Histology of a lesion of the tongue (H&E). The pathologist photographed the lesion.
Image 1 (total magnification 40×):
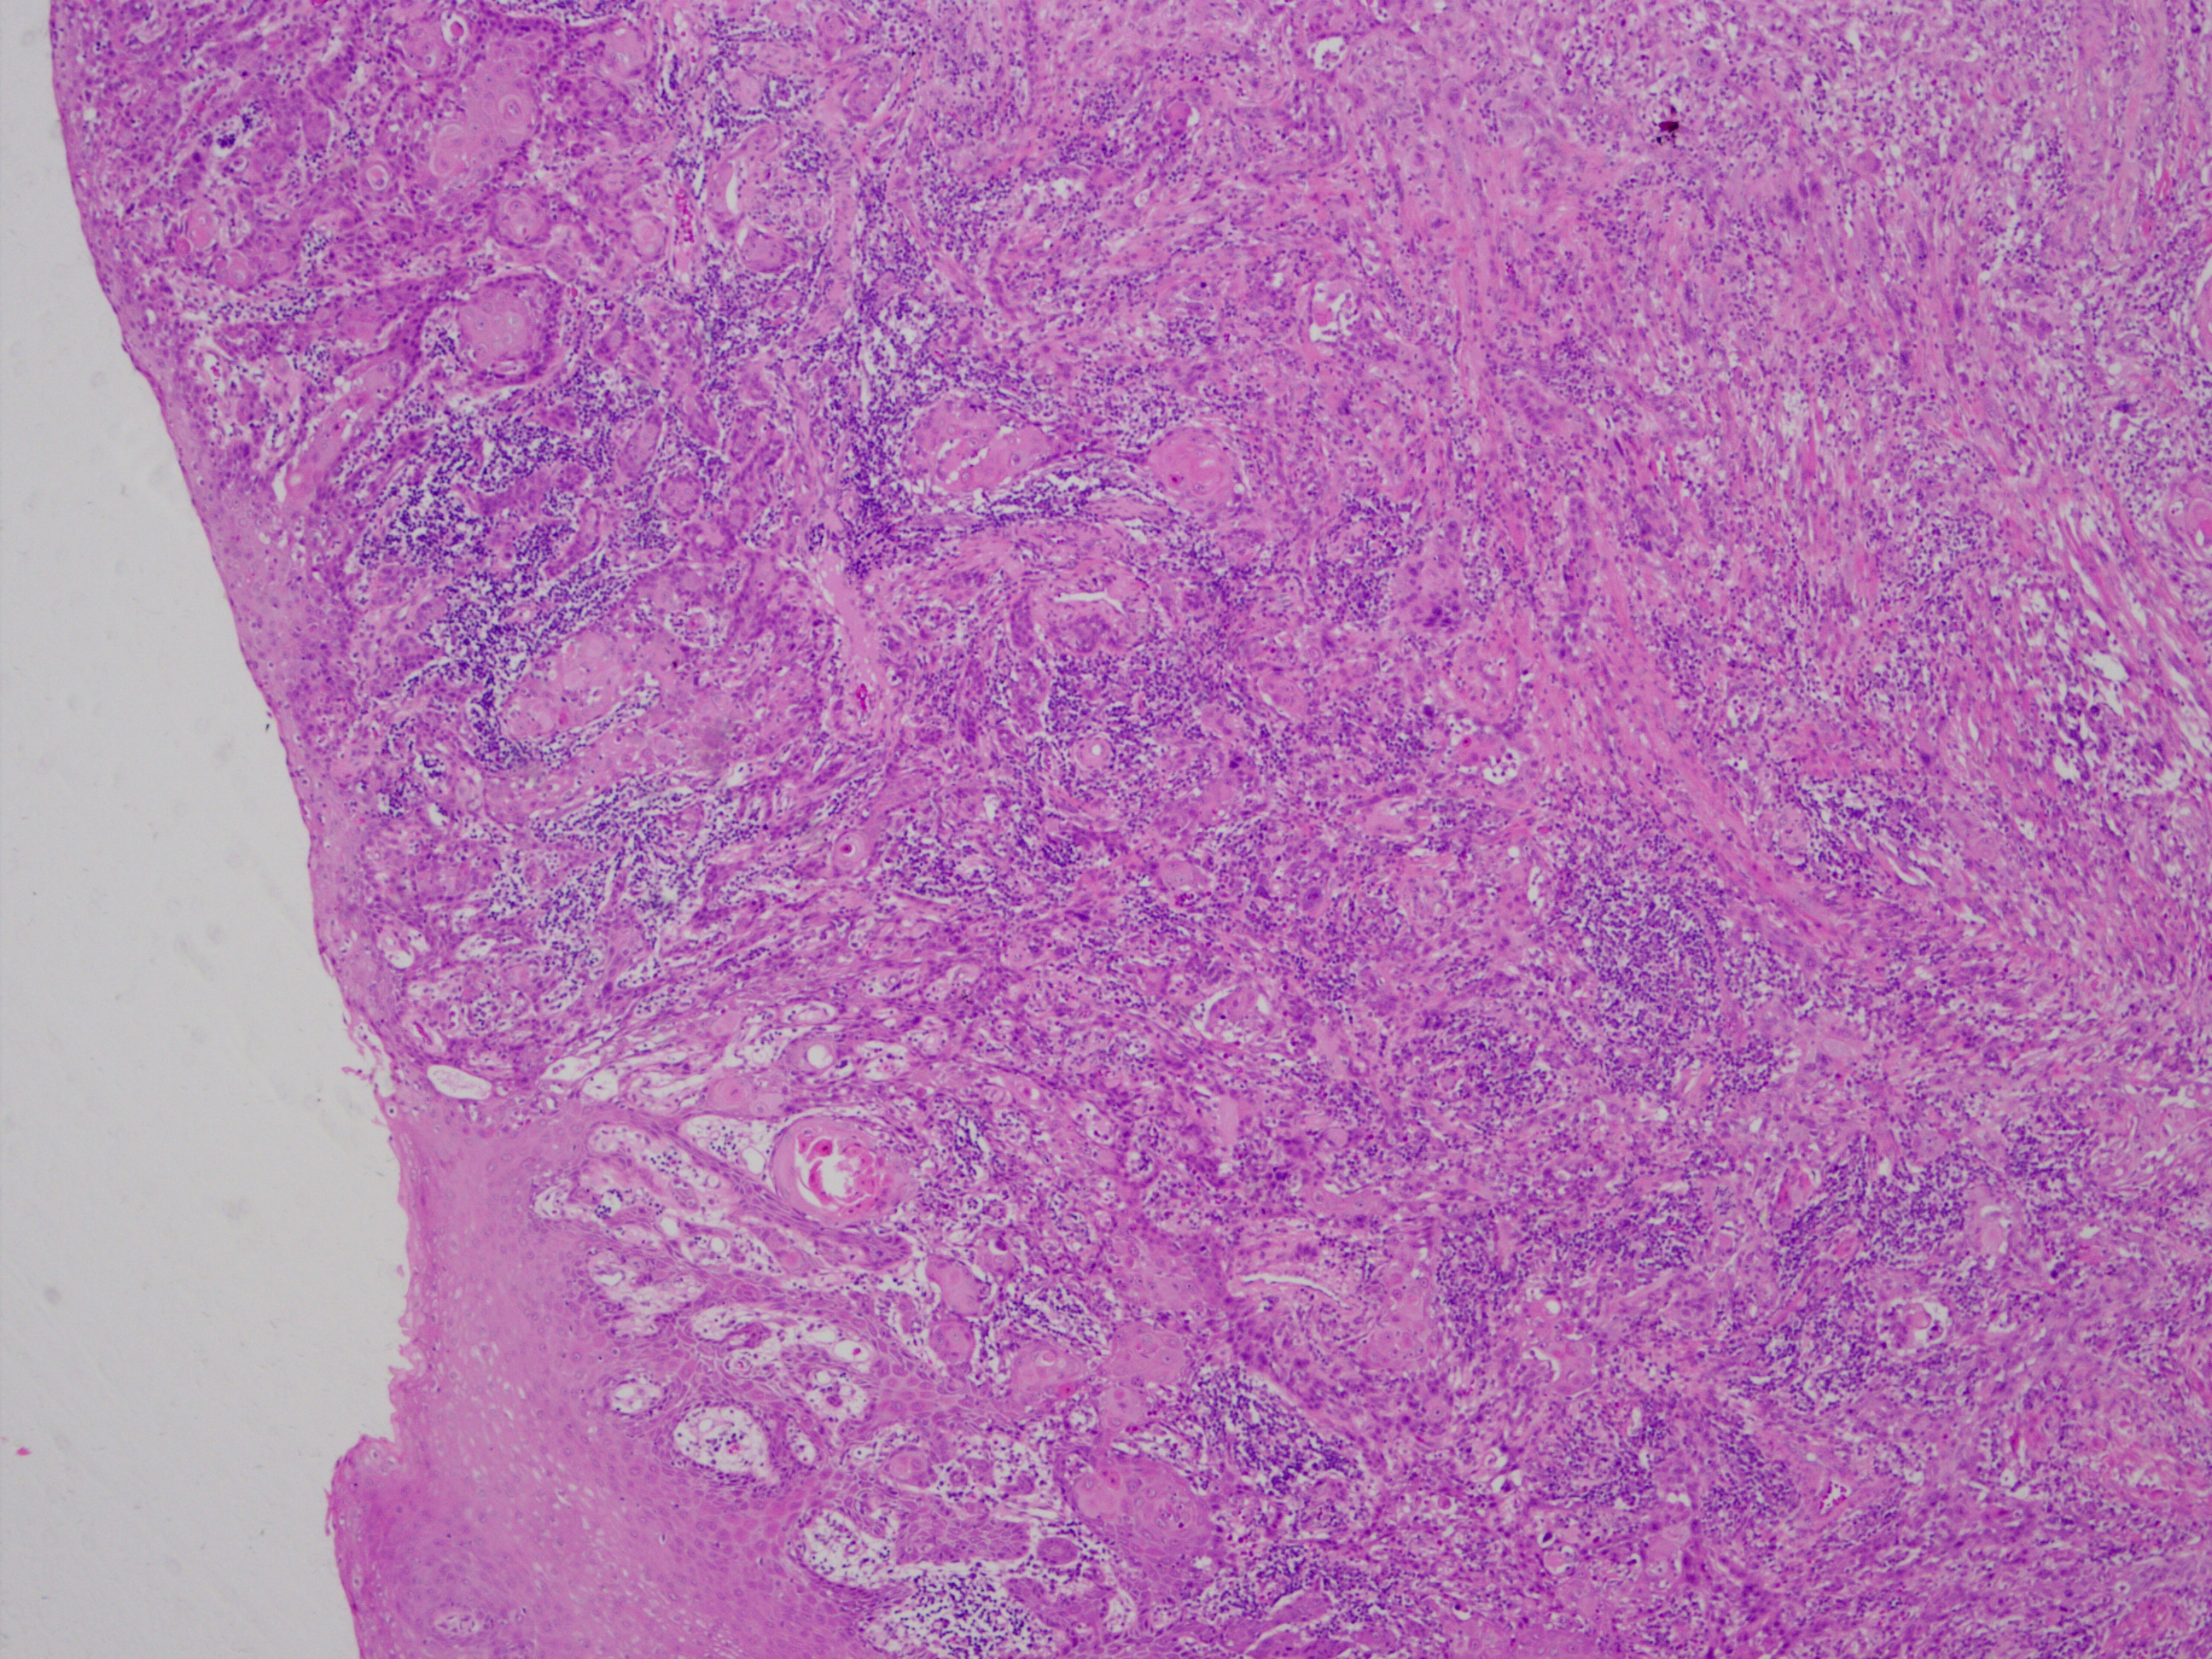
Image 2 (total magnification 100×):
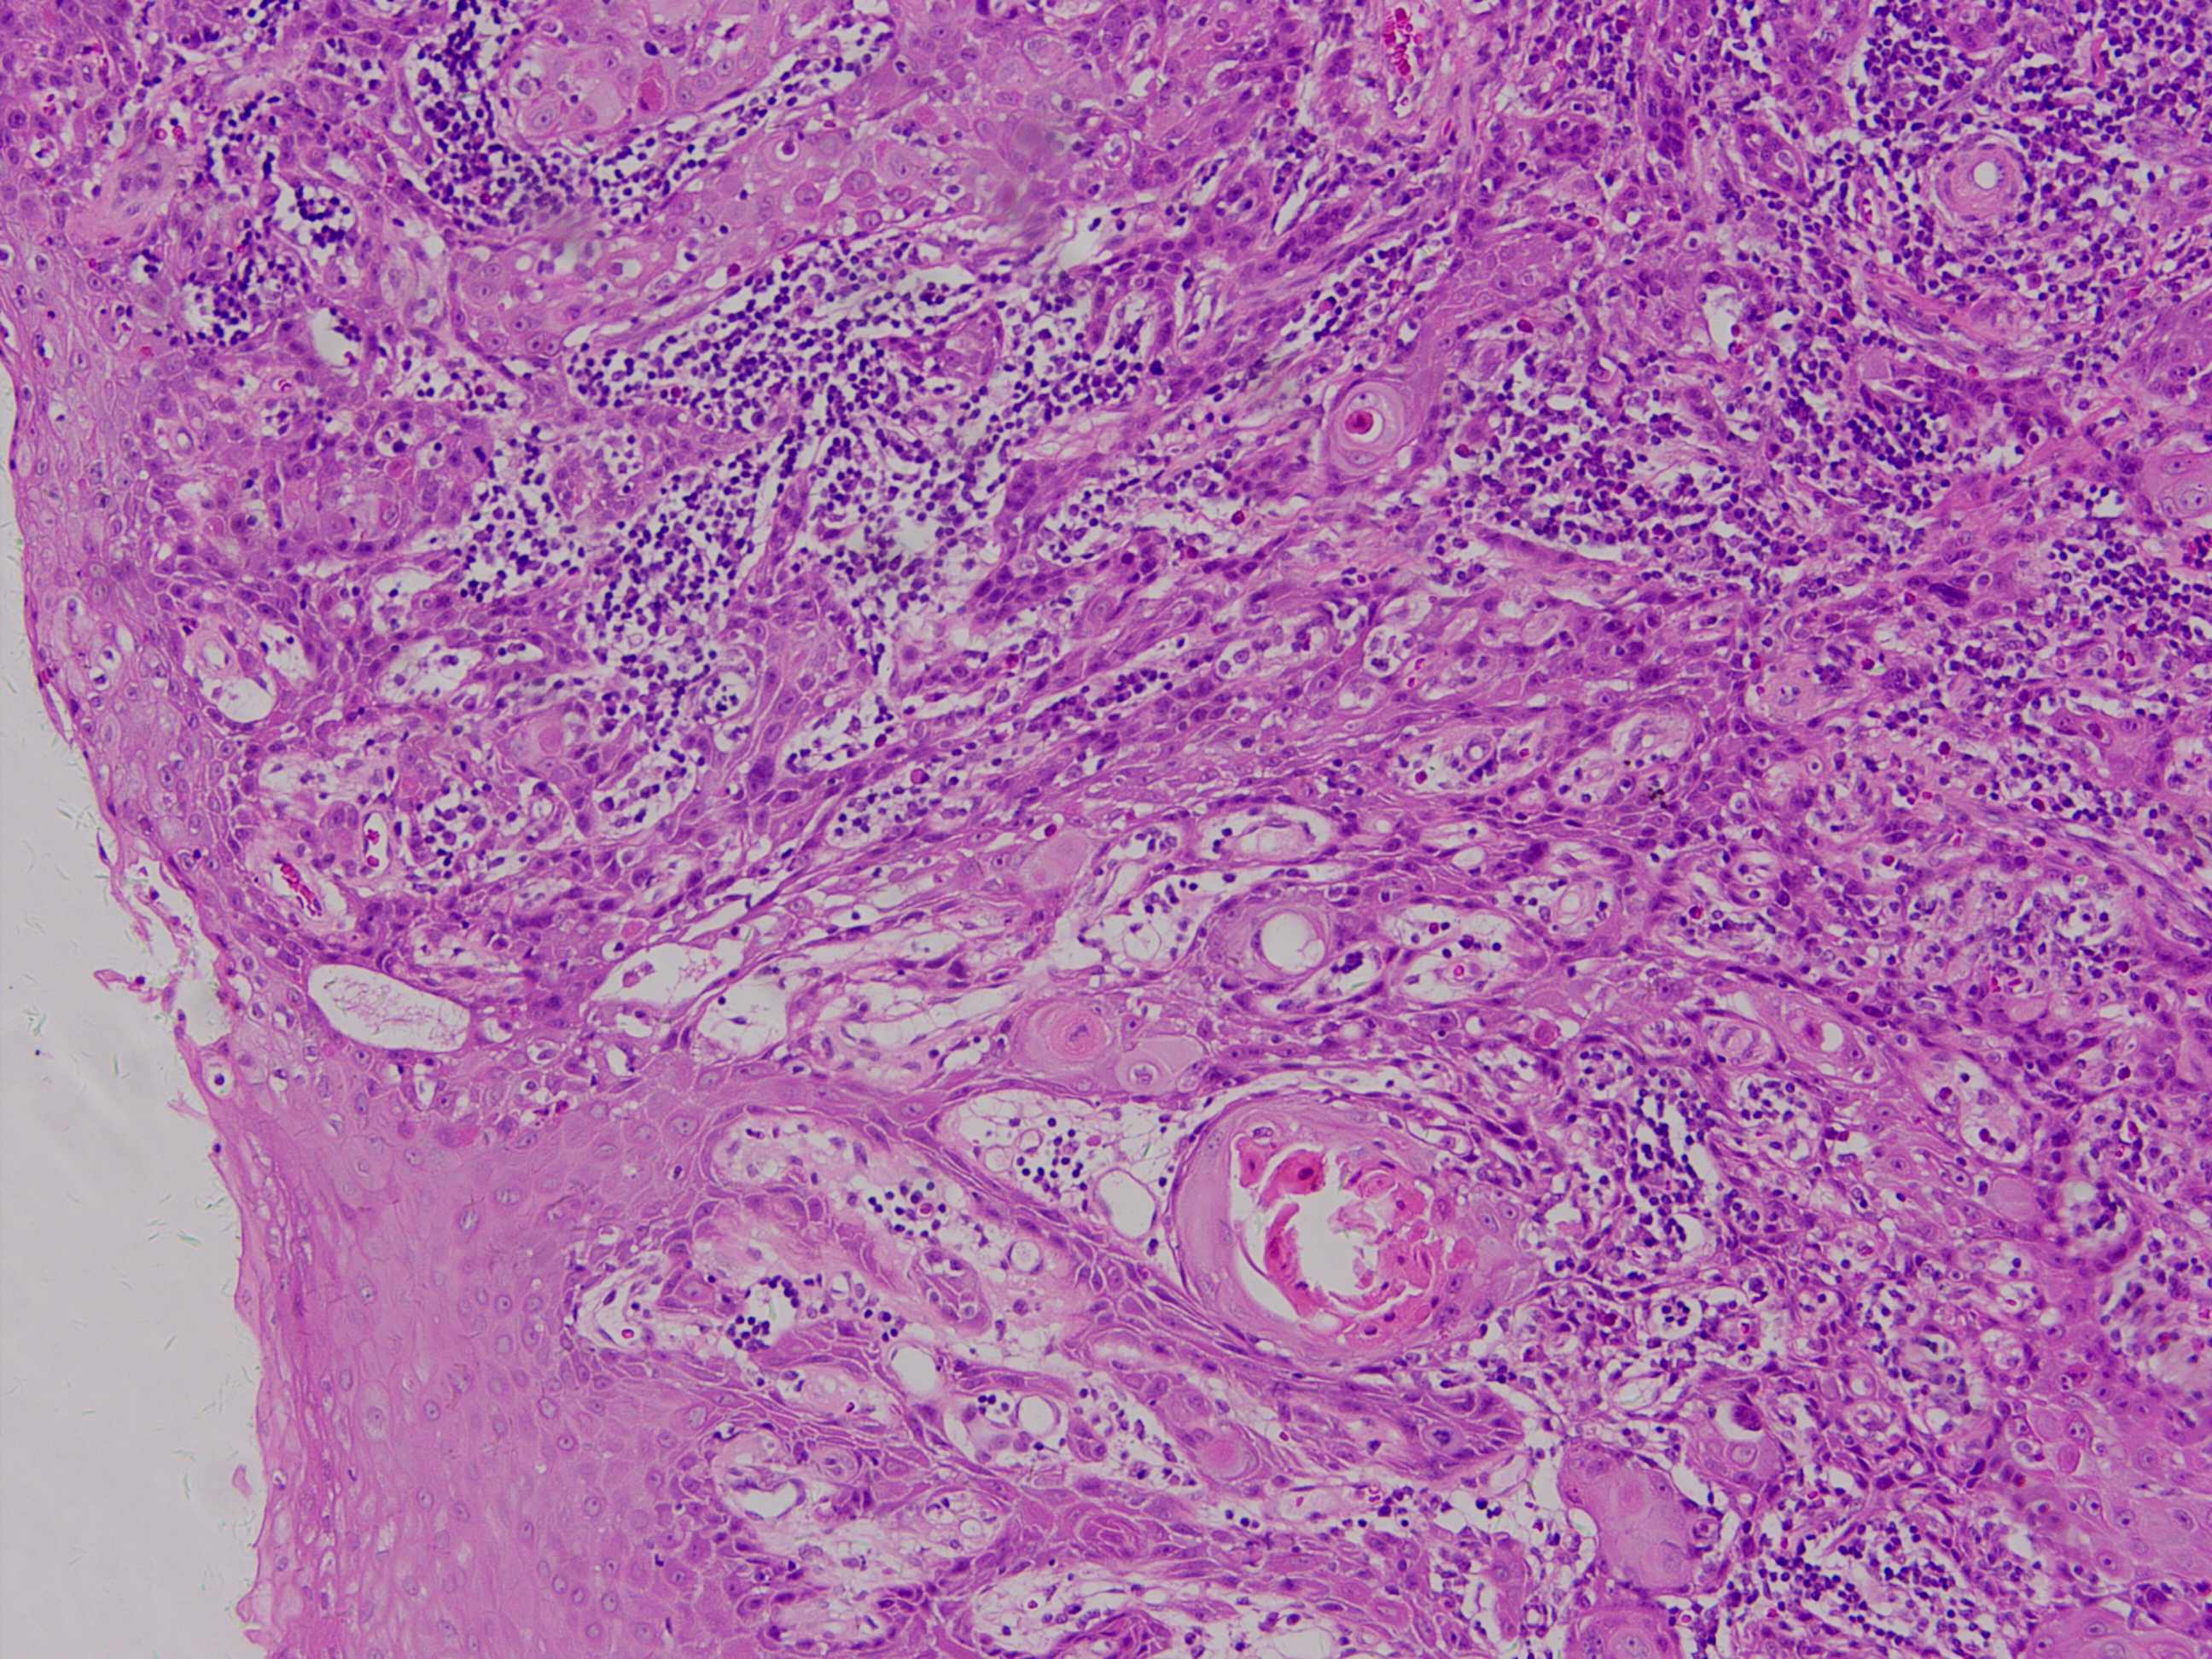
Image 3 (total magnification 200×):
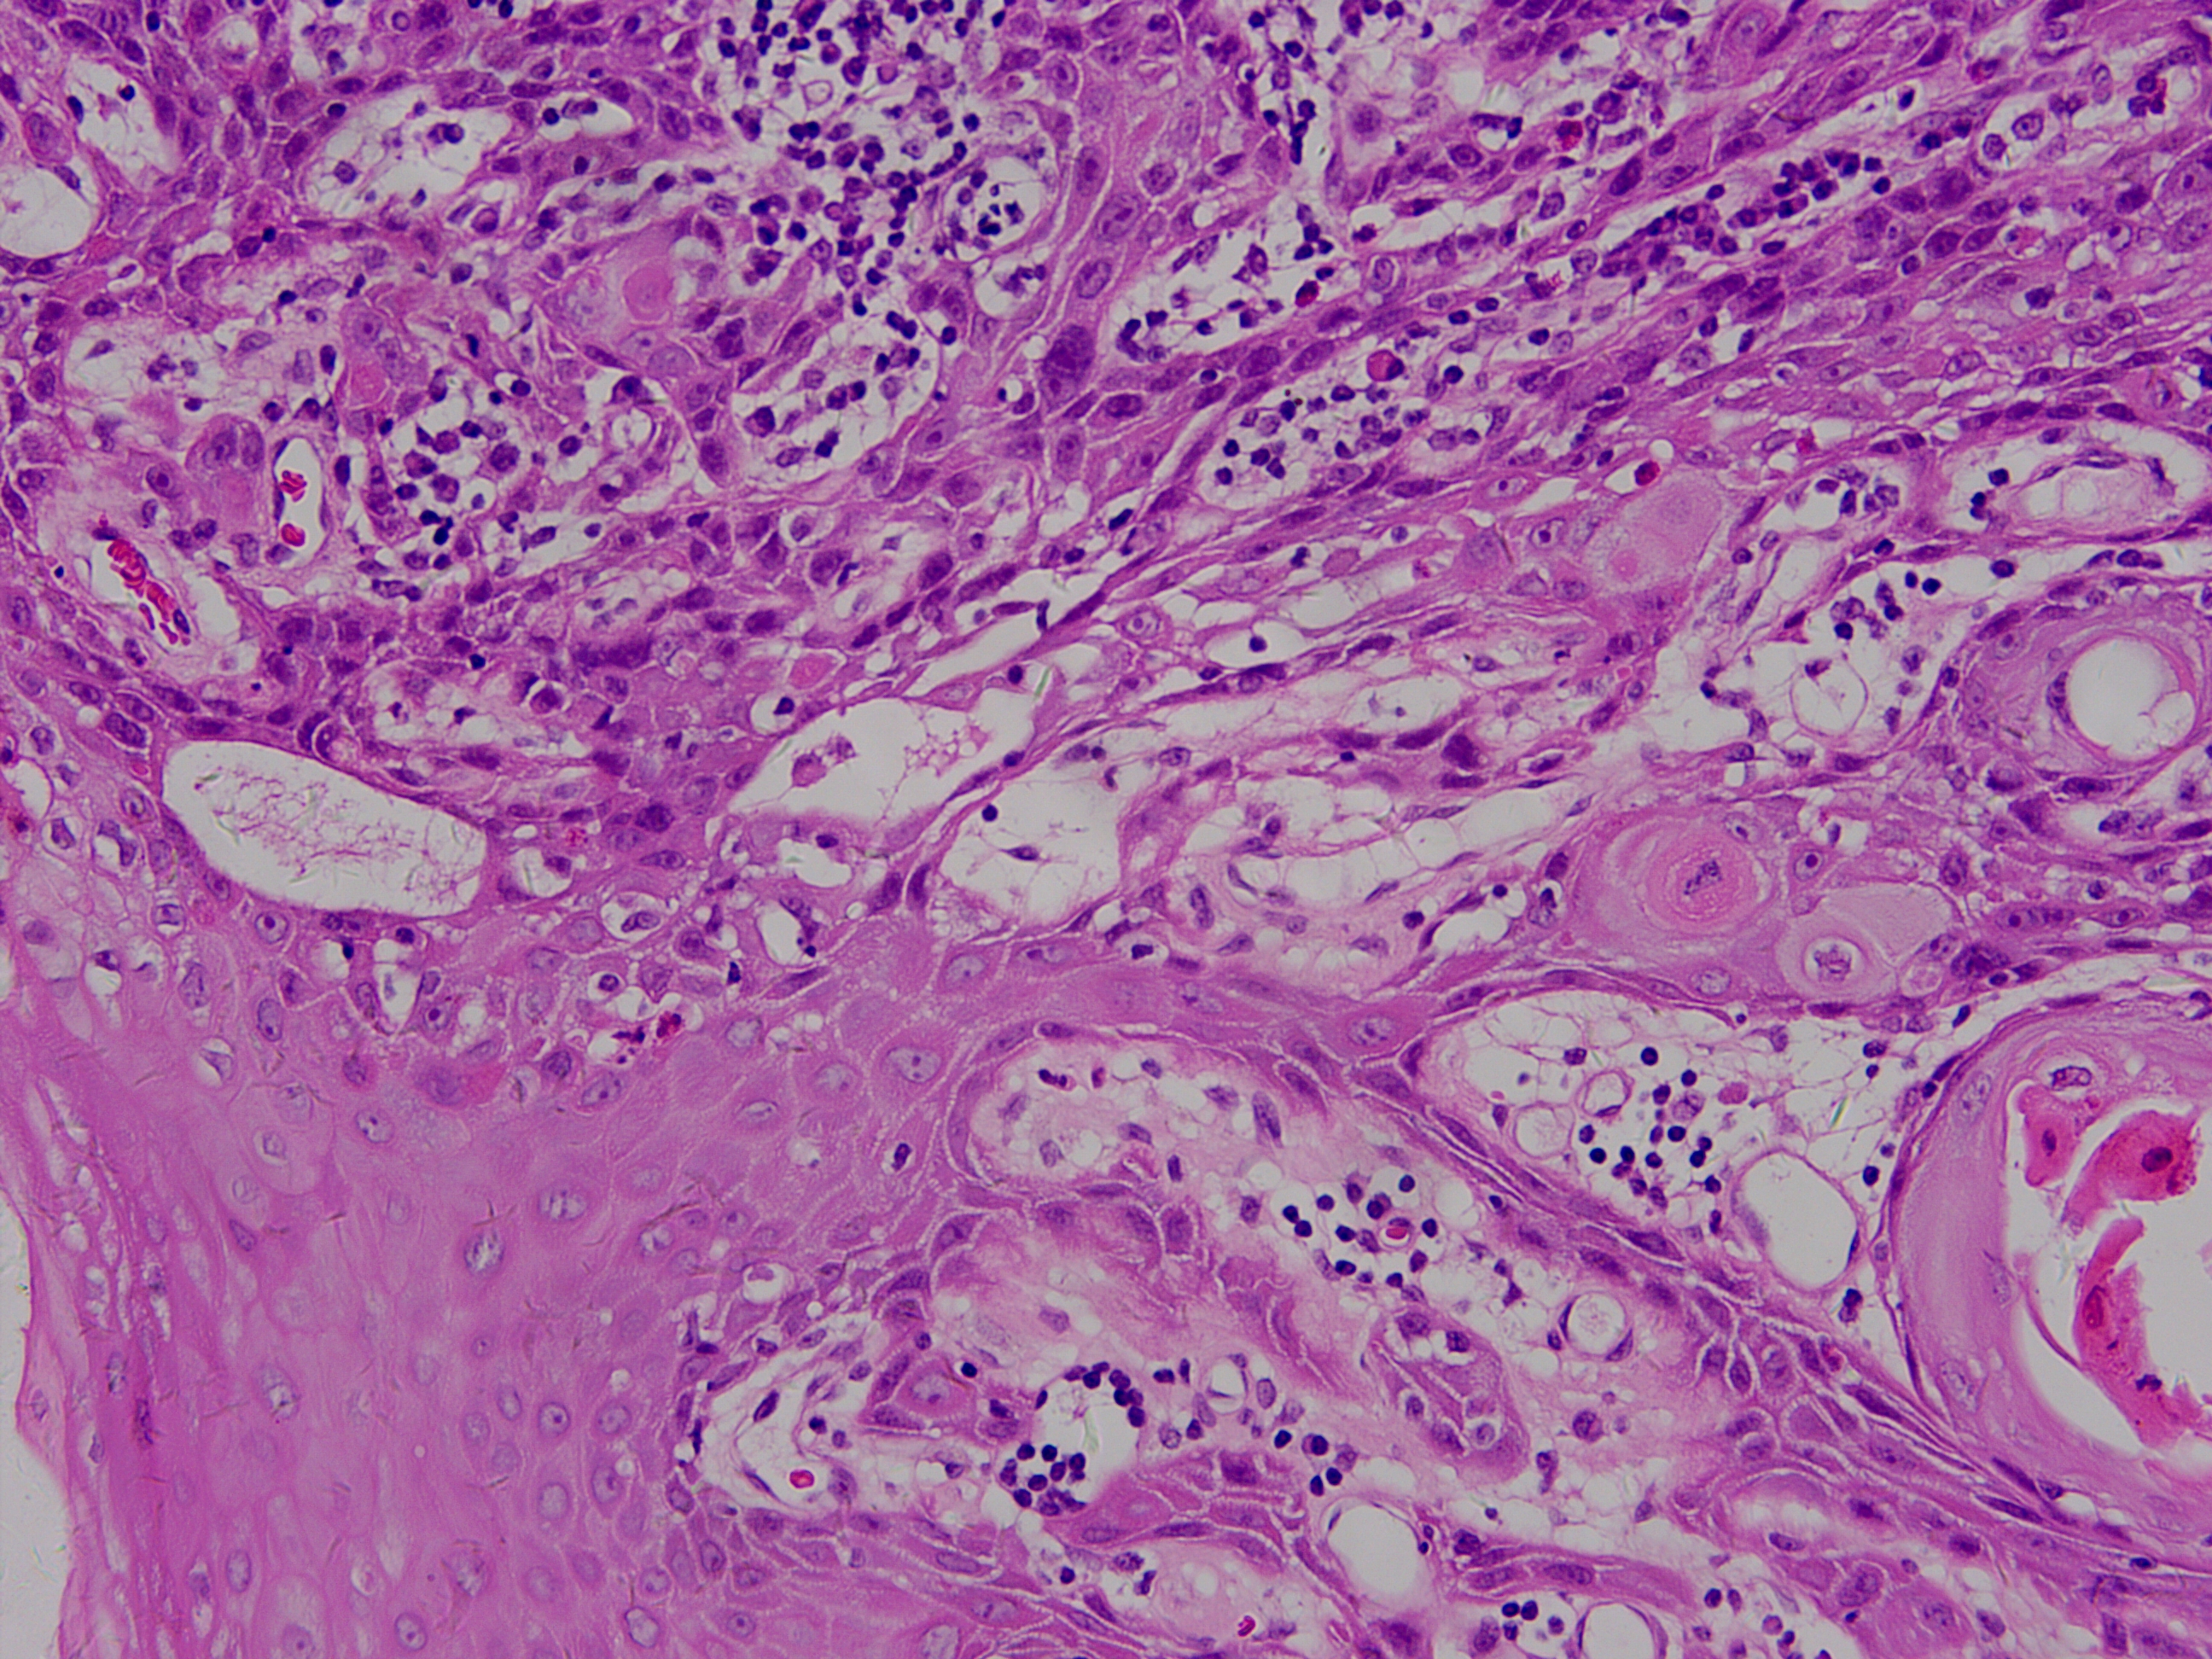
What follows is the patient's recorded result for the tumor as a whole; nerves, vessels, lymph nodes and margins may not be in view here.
The patient's tumor was reported as poorly differentiated squamous cell carcinoma (G3). Recorded findings include regional lymph node metastasis. The record shows no perineural invasion or vascular invasion. The resection margin was recorded as clear of tumor.